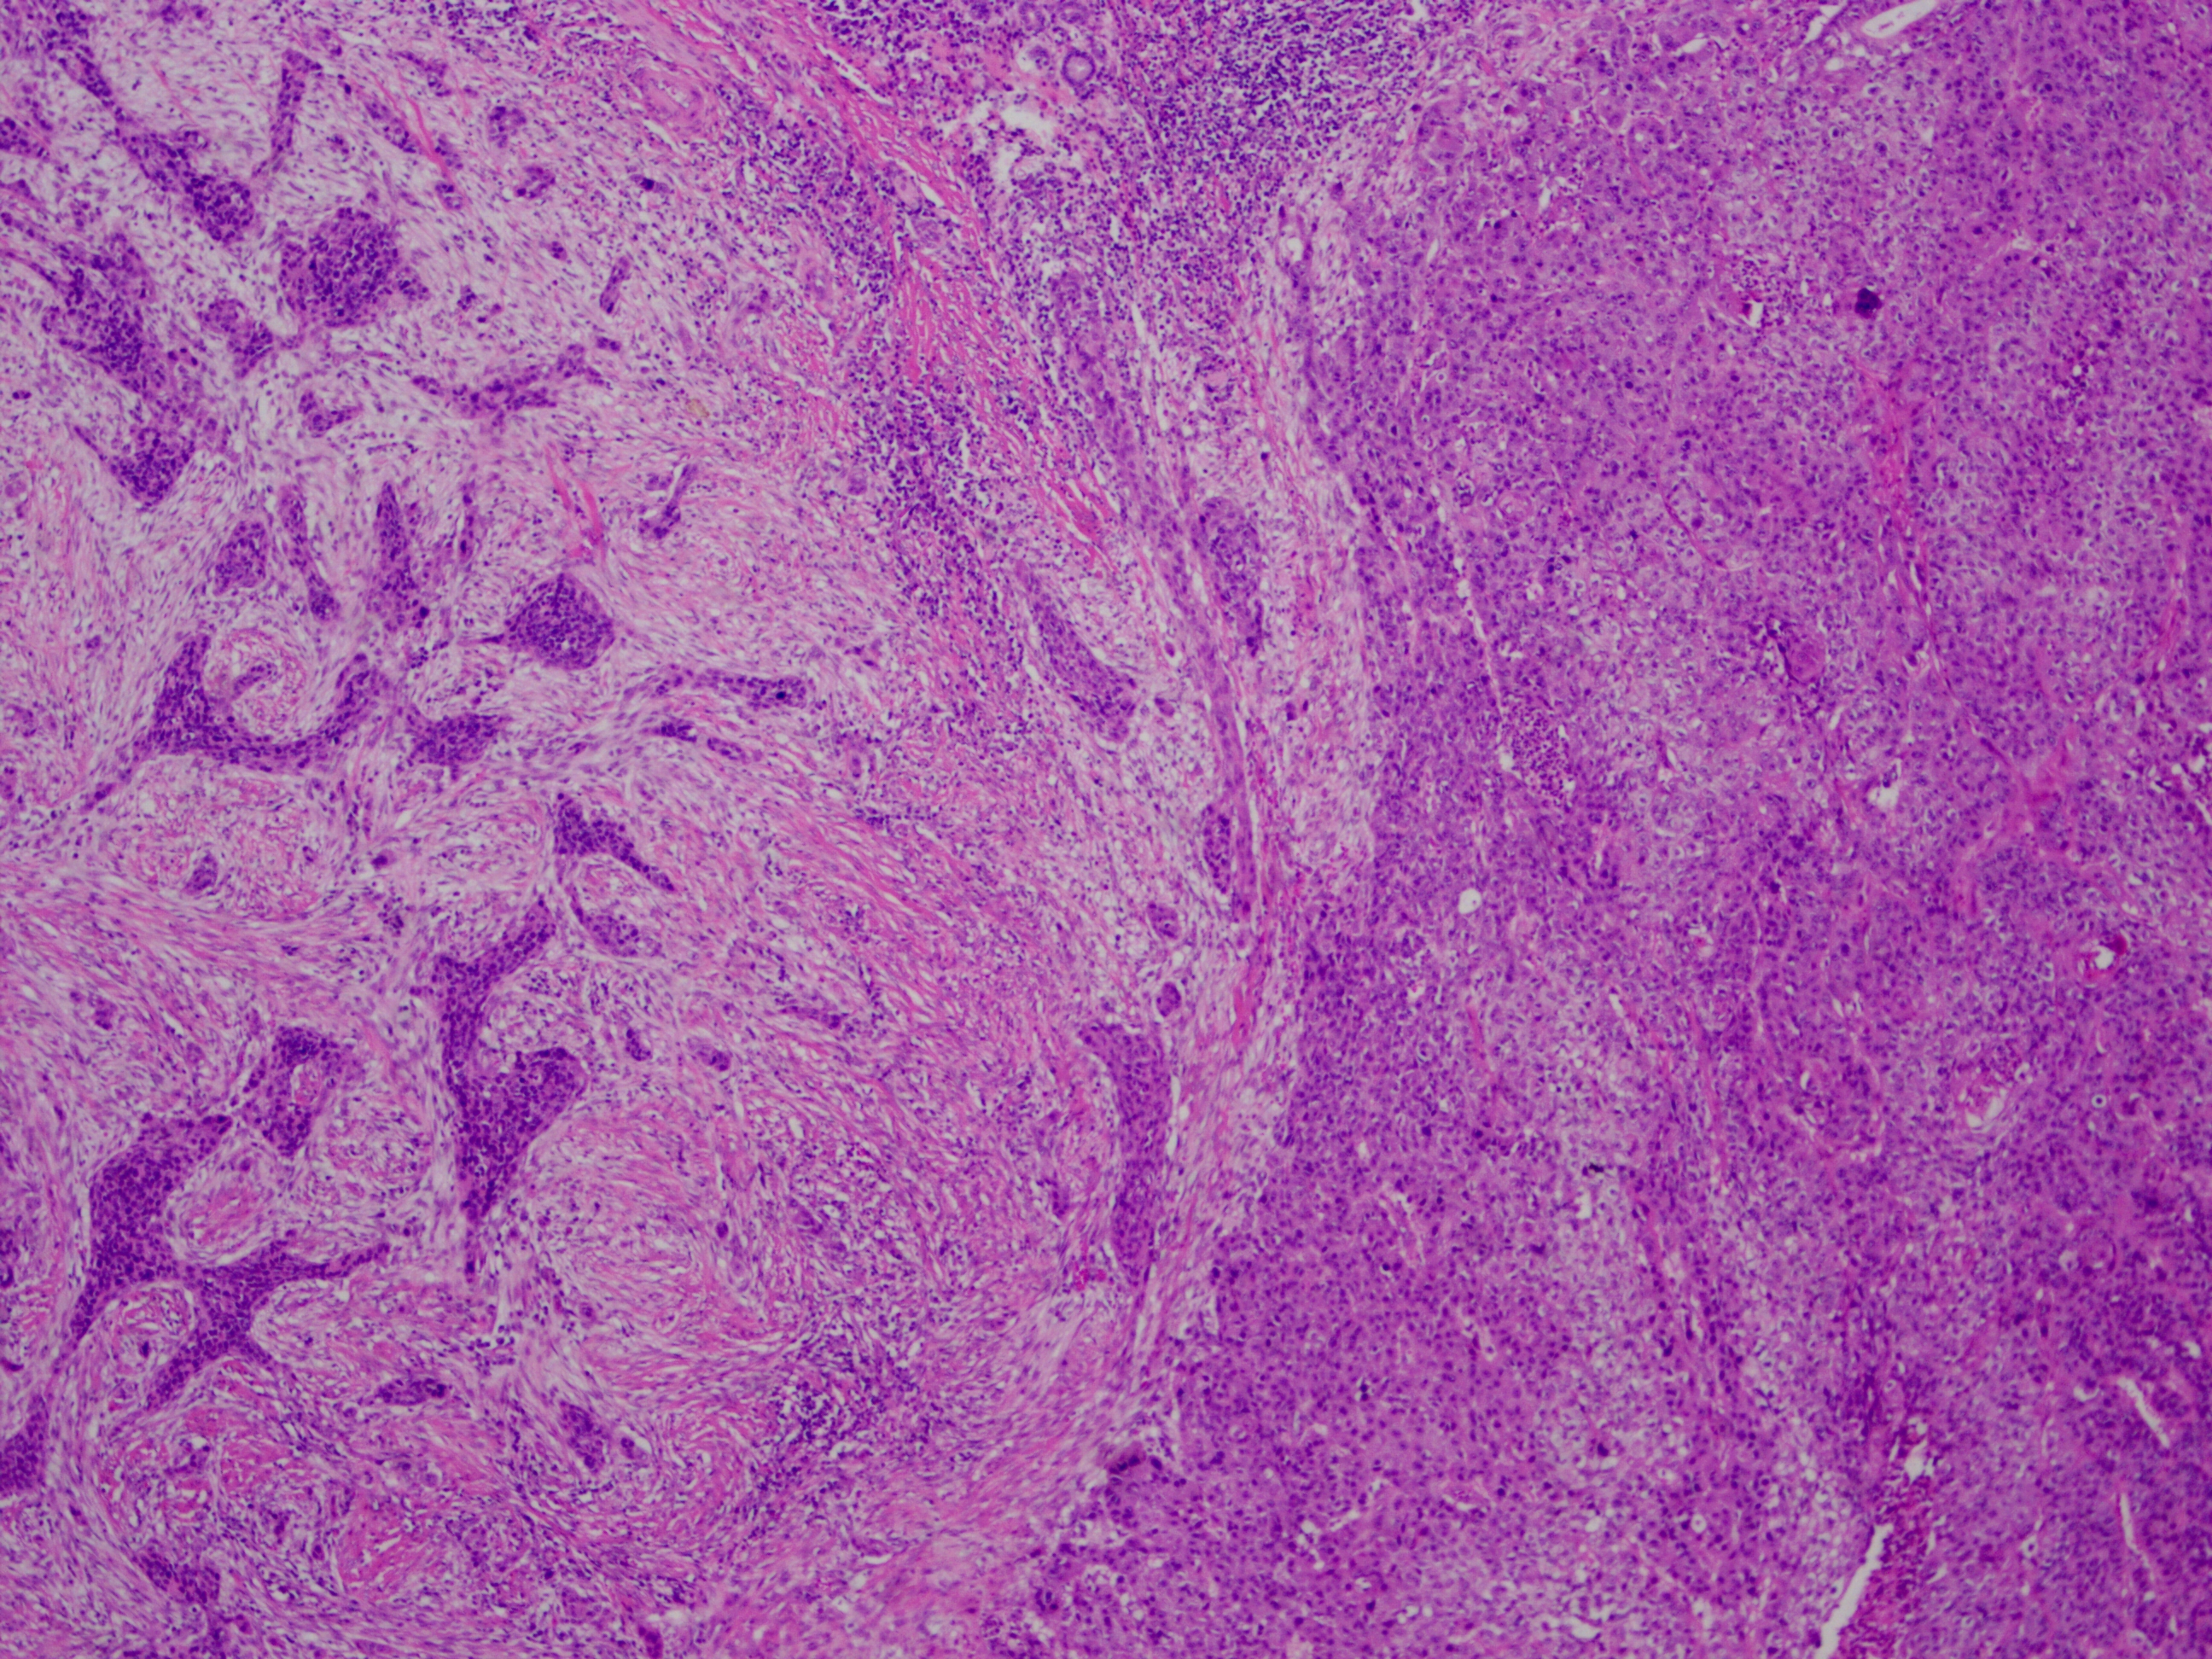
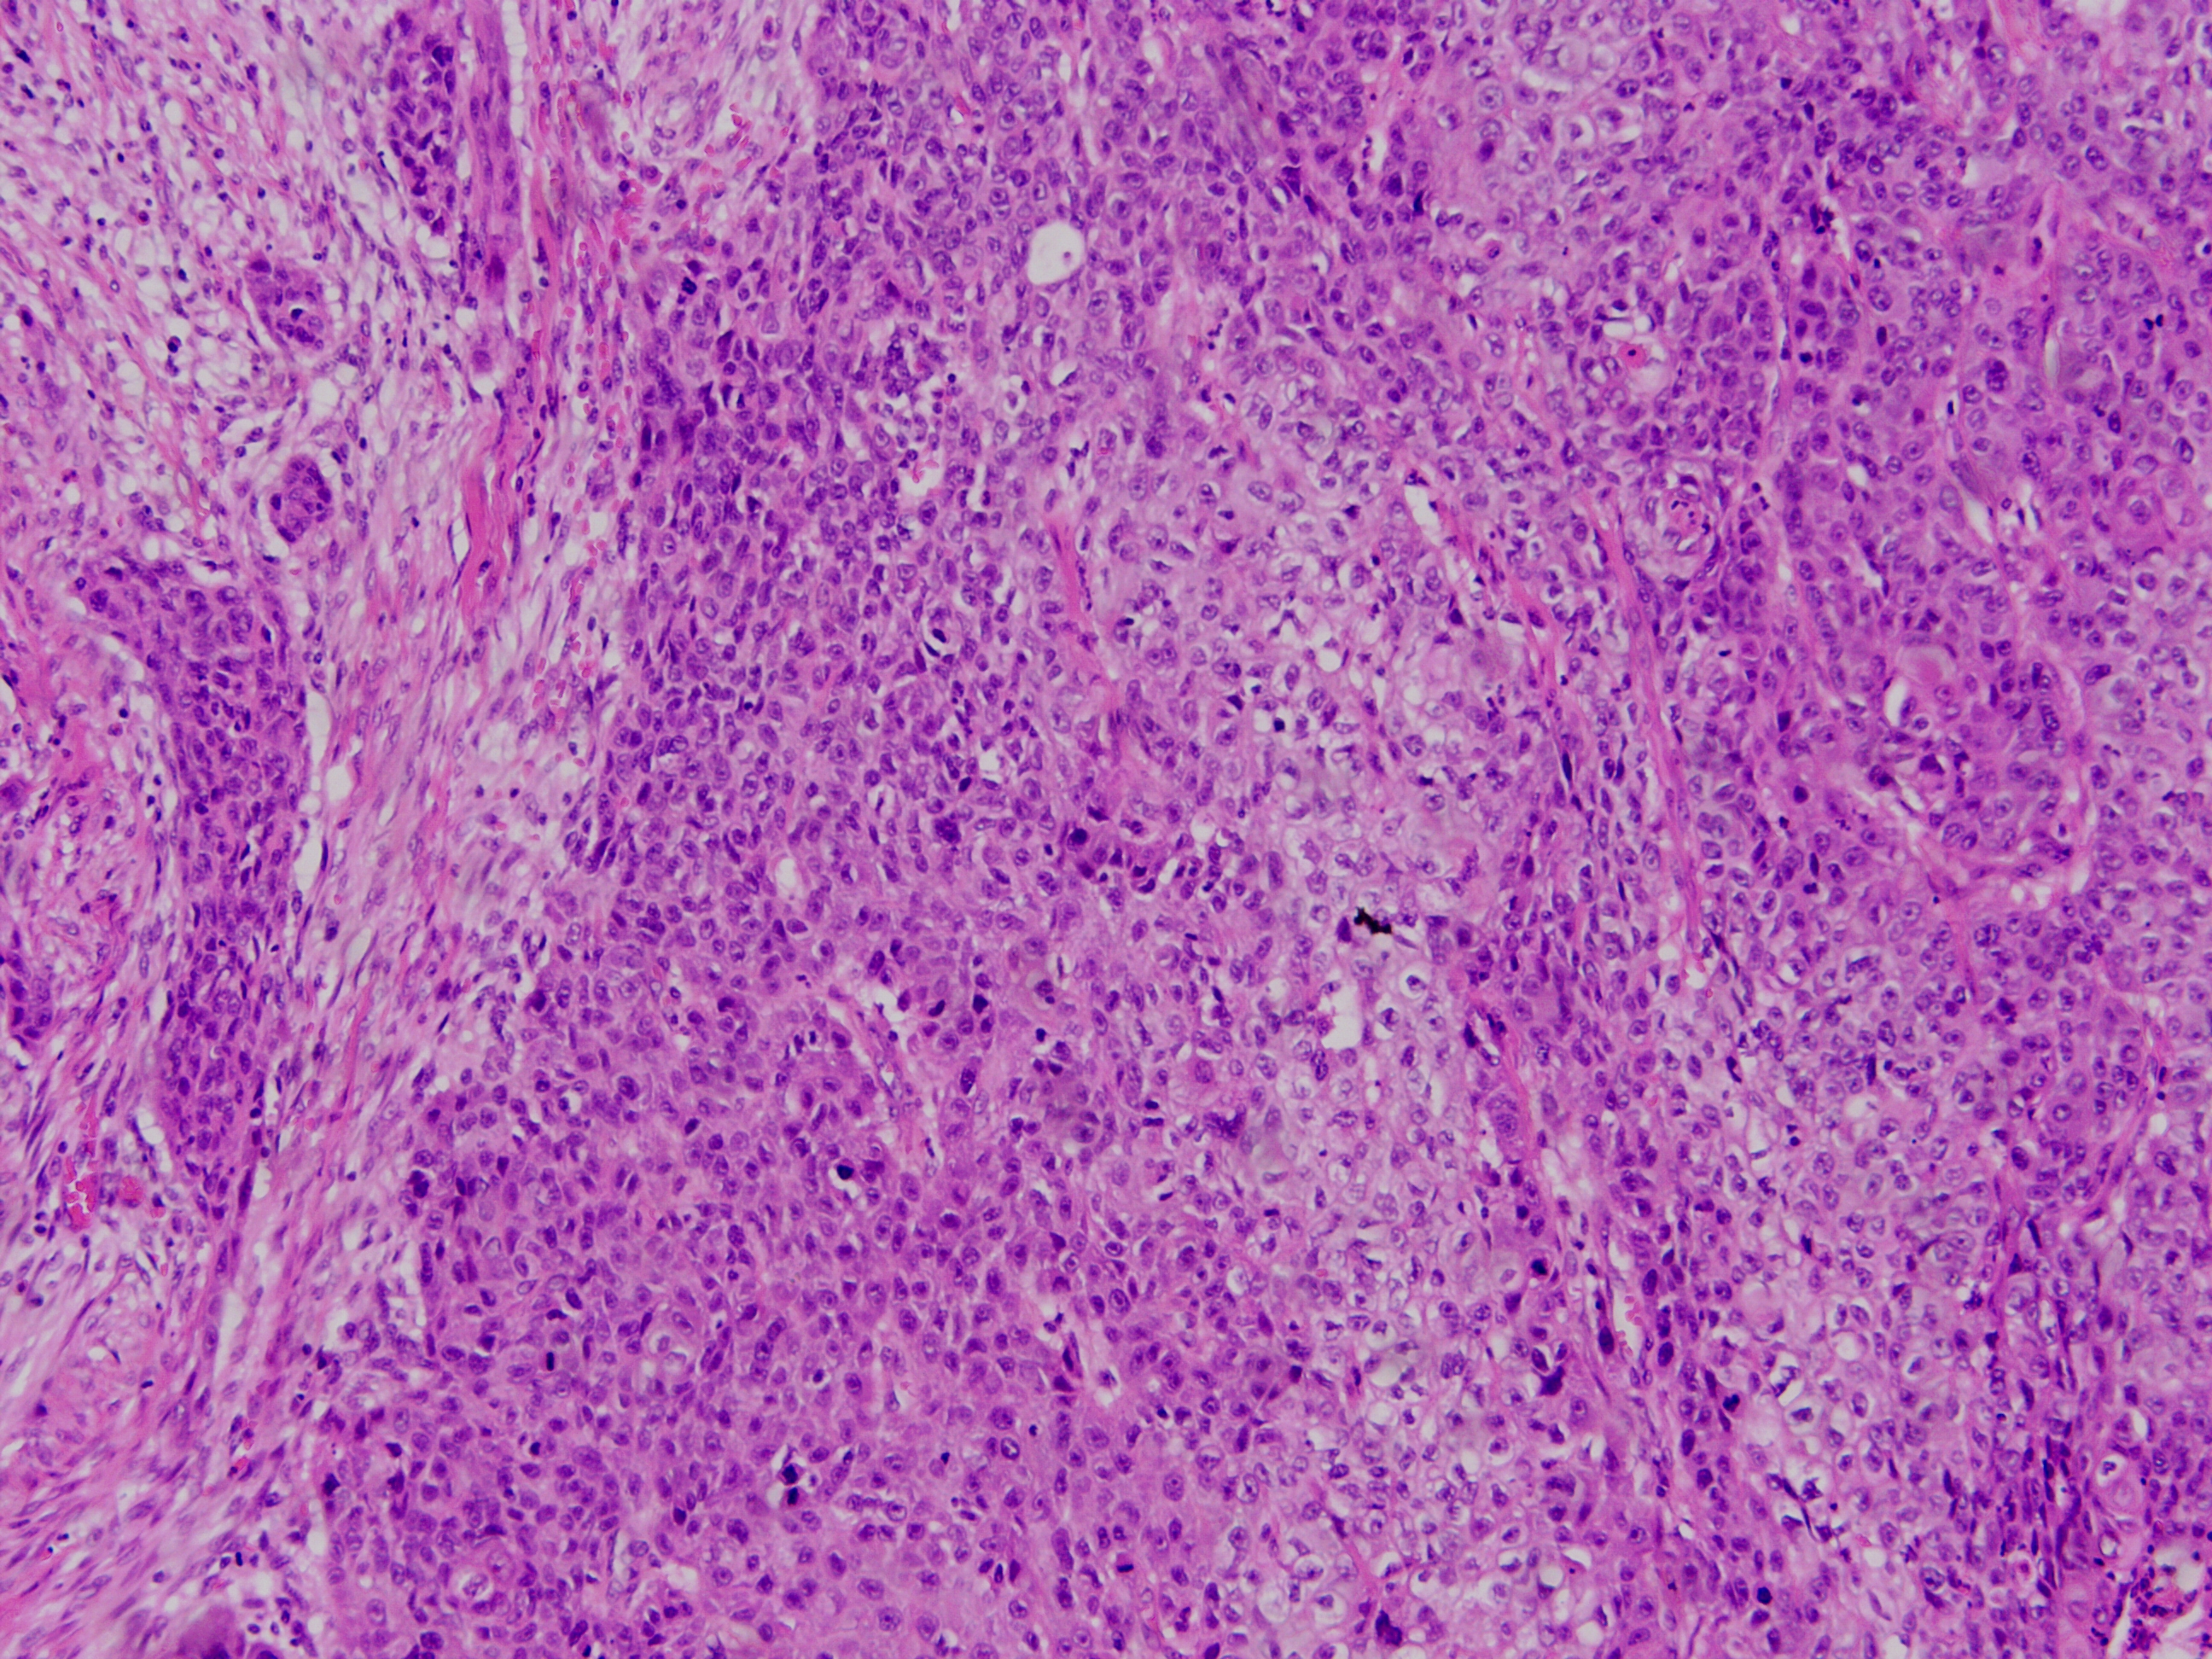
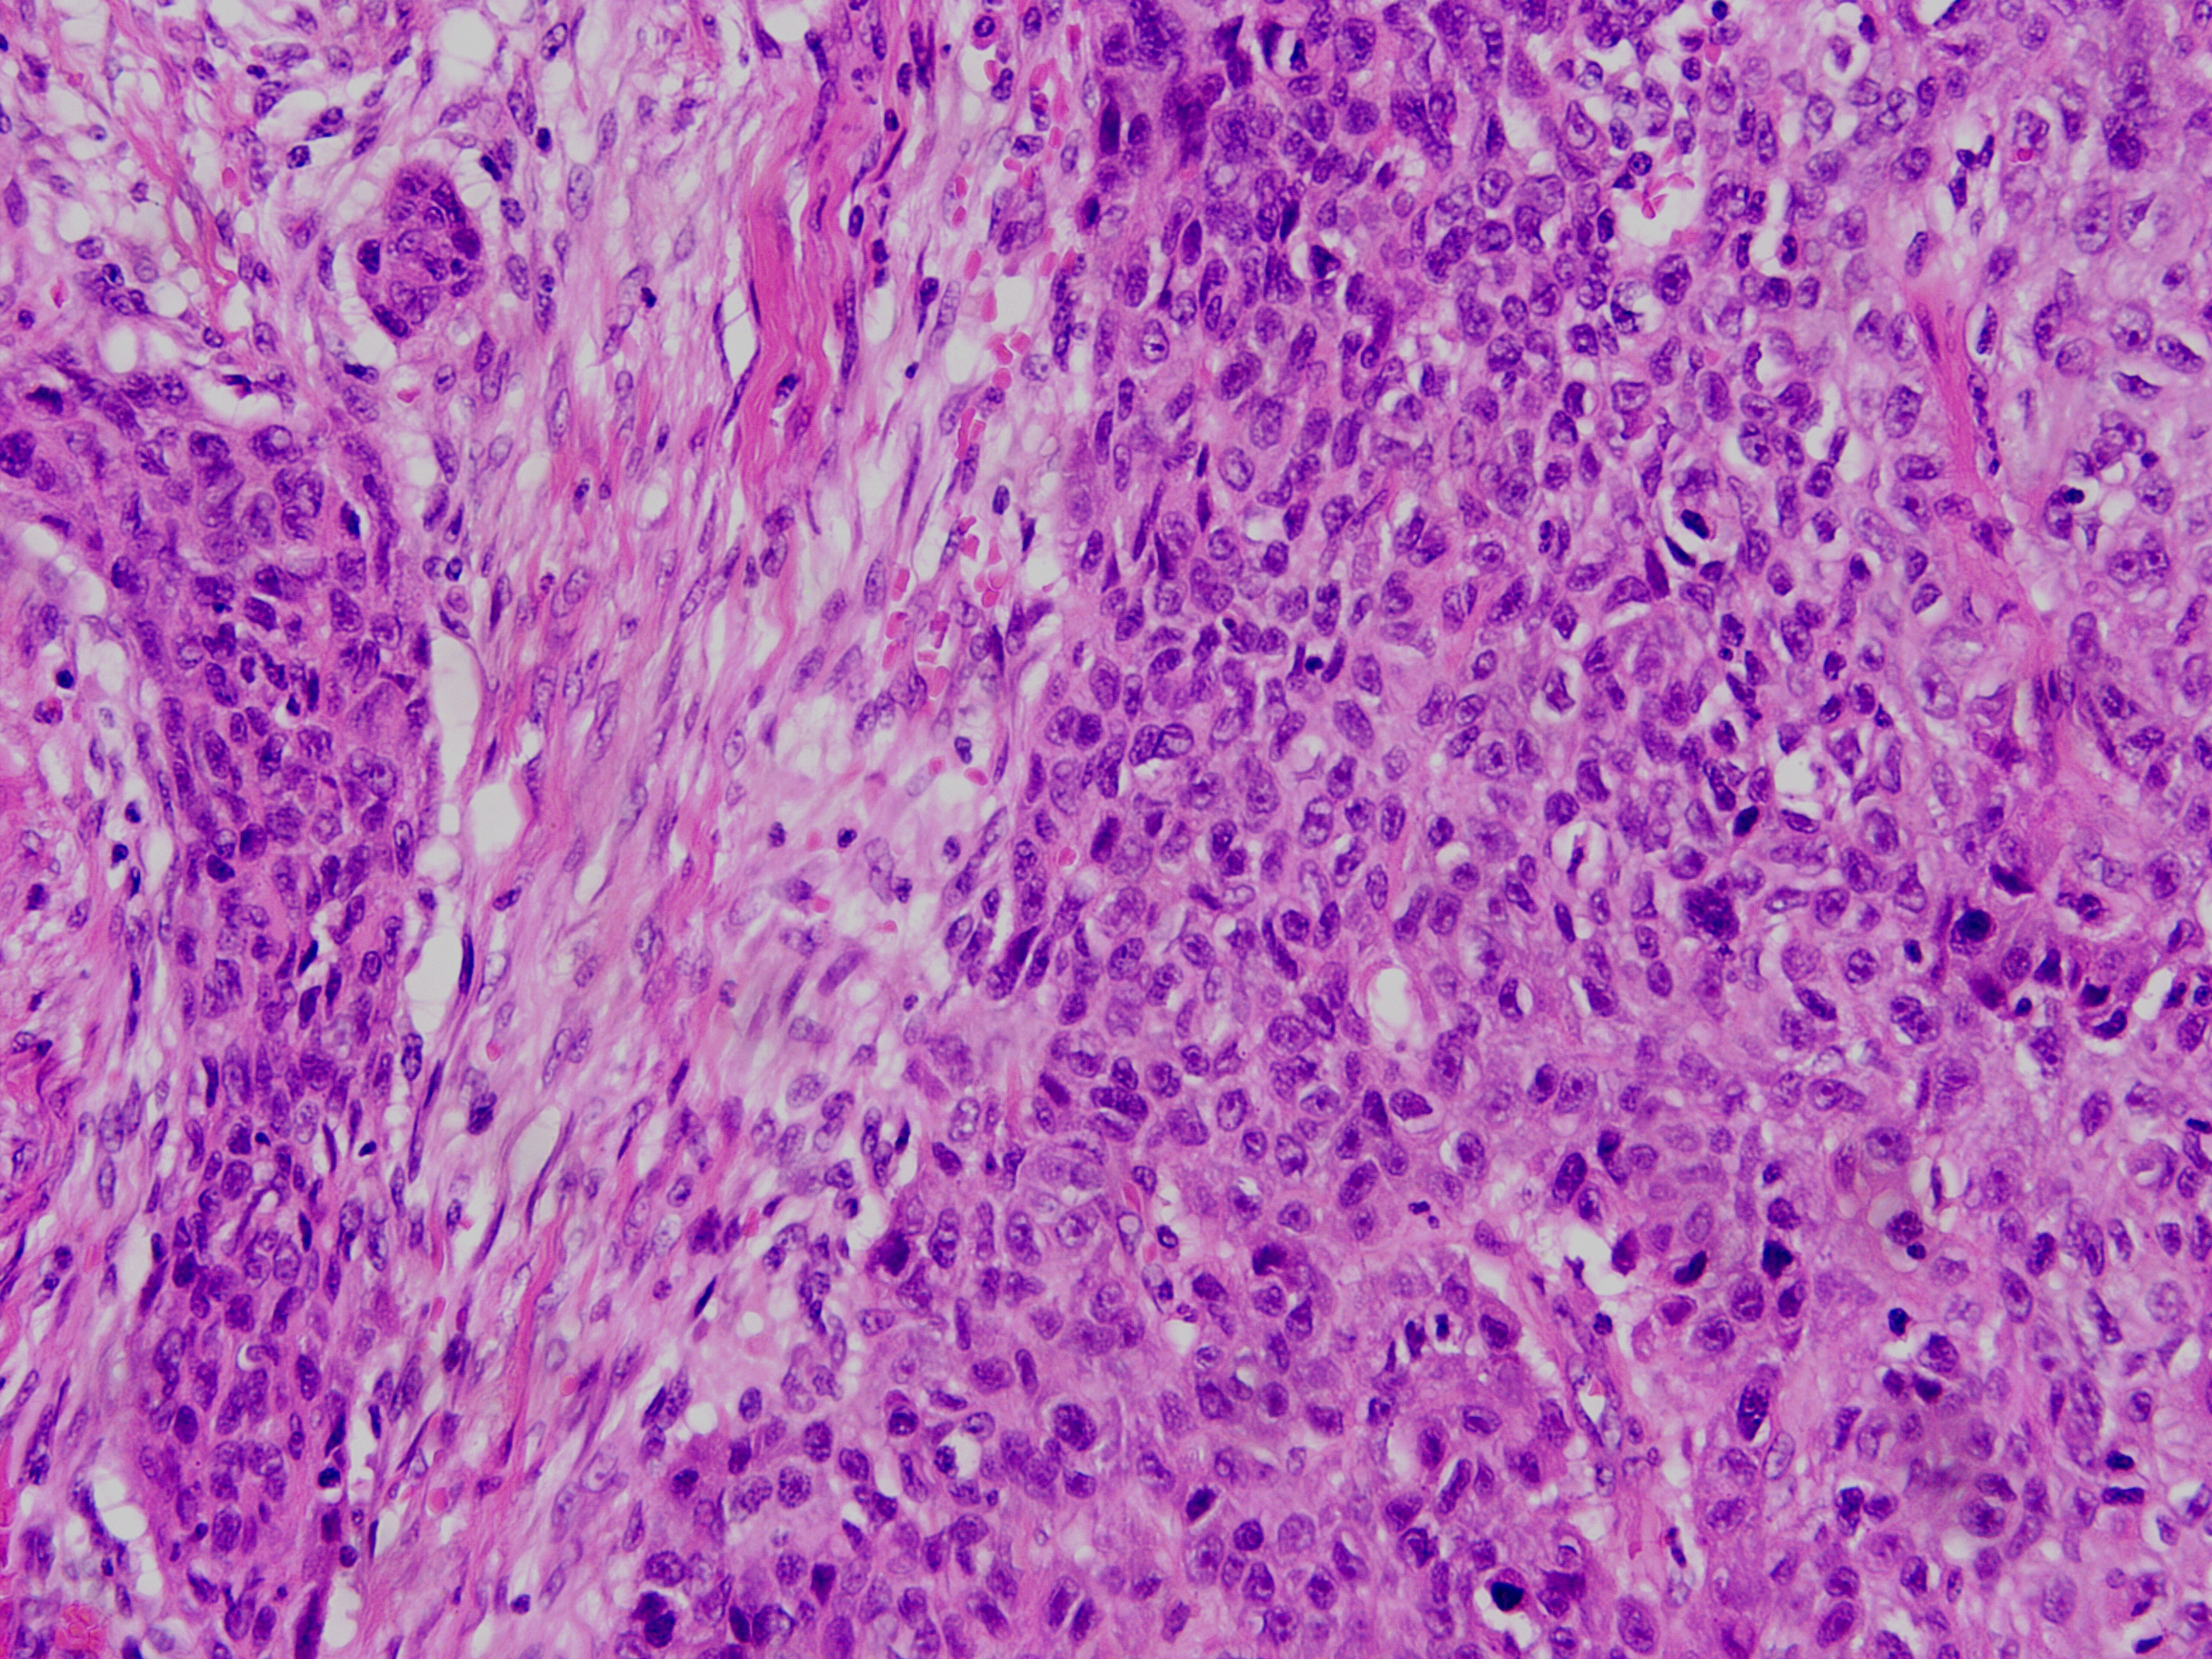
Light microscopy, hematoxylin and eosin stain, tissue from the gingiva or jaw. In view is the center of the lesion with objectives of 4×, 10× and 20×, in that order.
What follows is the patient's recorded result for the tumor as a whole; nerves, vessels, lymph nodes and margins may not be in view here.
The tumor was diagnosed as squamous cell carcinoma (SCC), poorly differentiated. The record does not list vascular invasion, perineural invasion (PNI) or lymph node metastasis. The resection margin was negative.